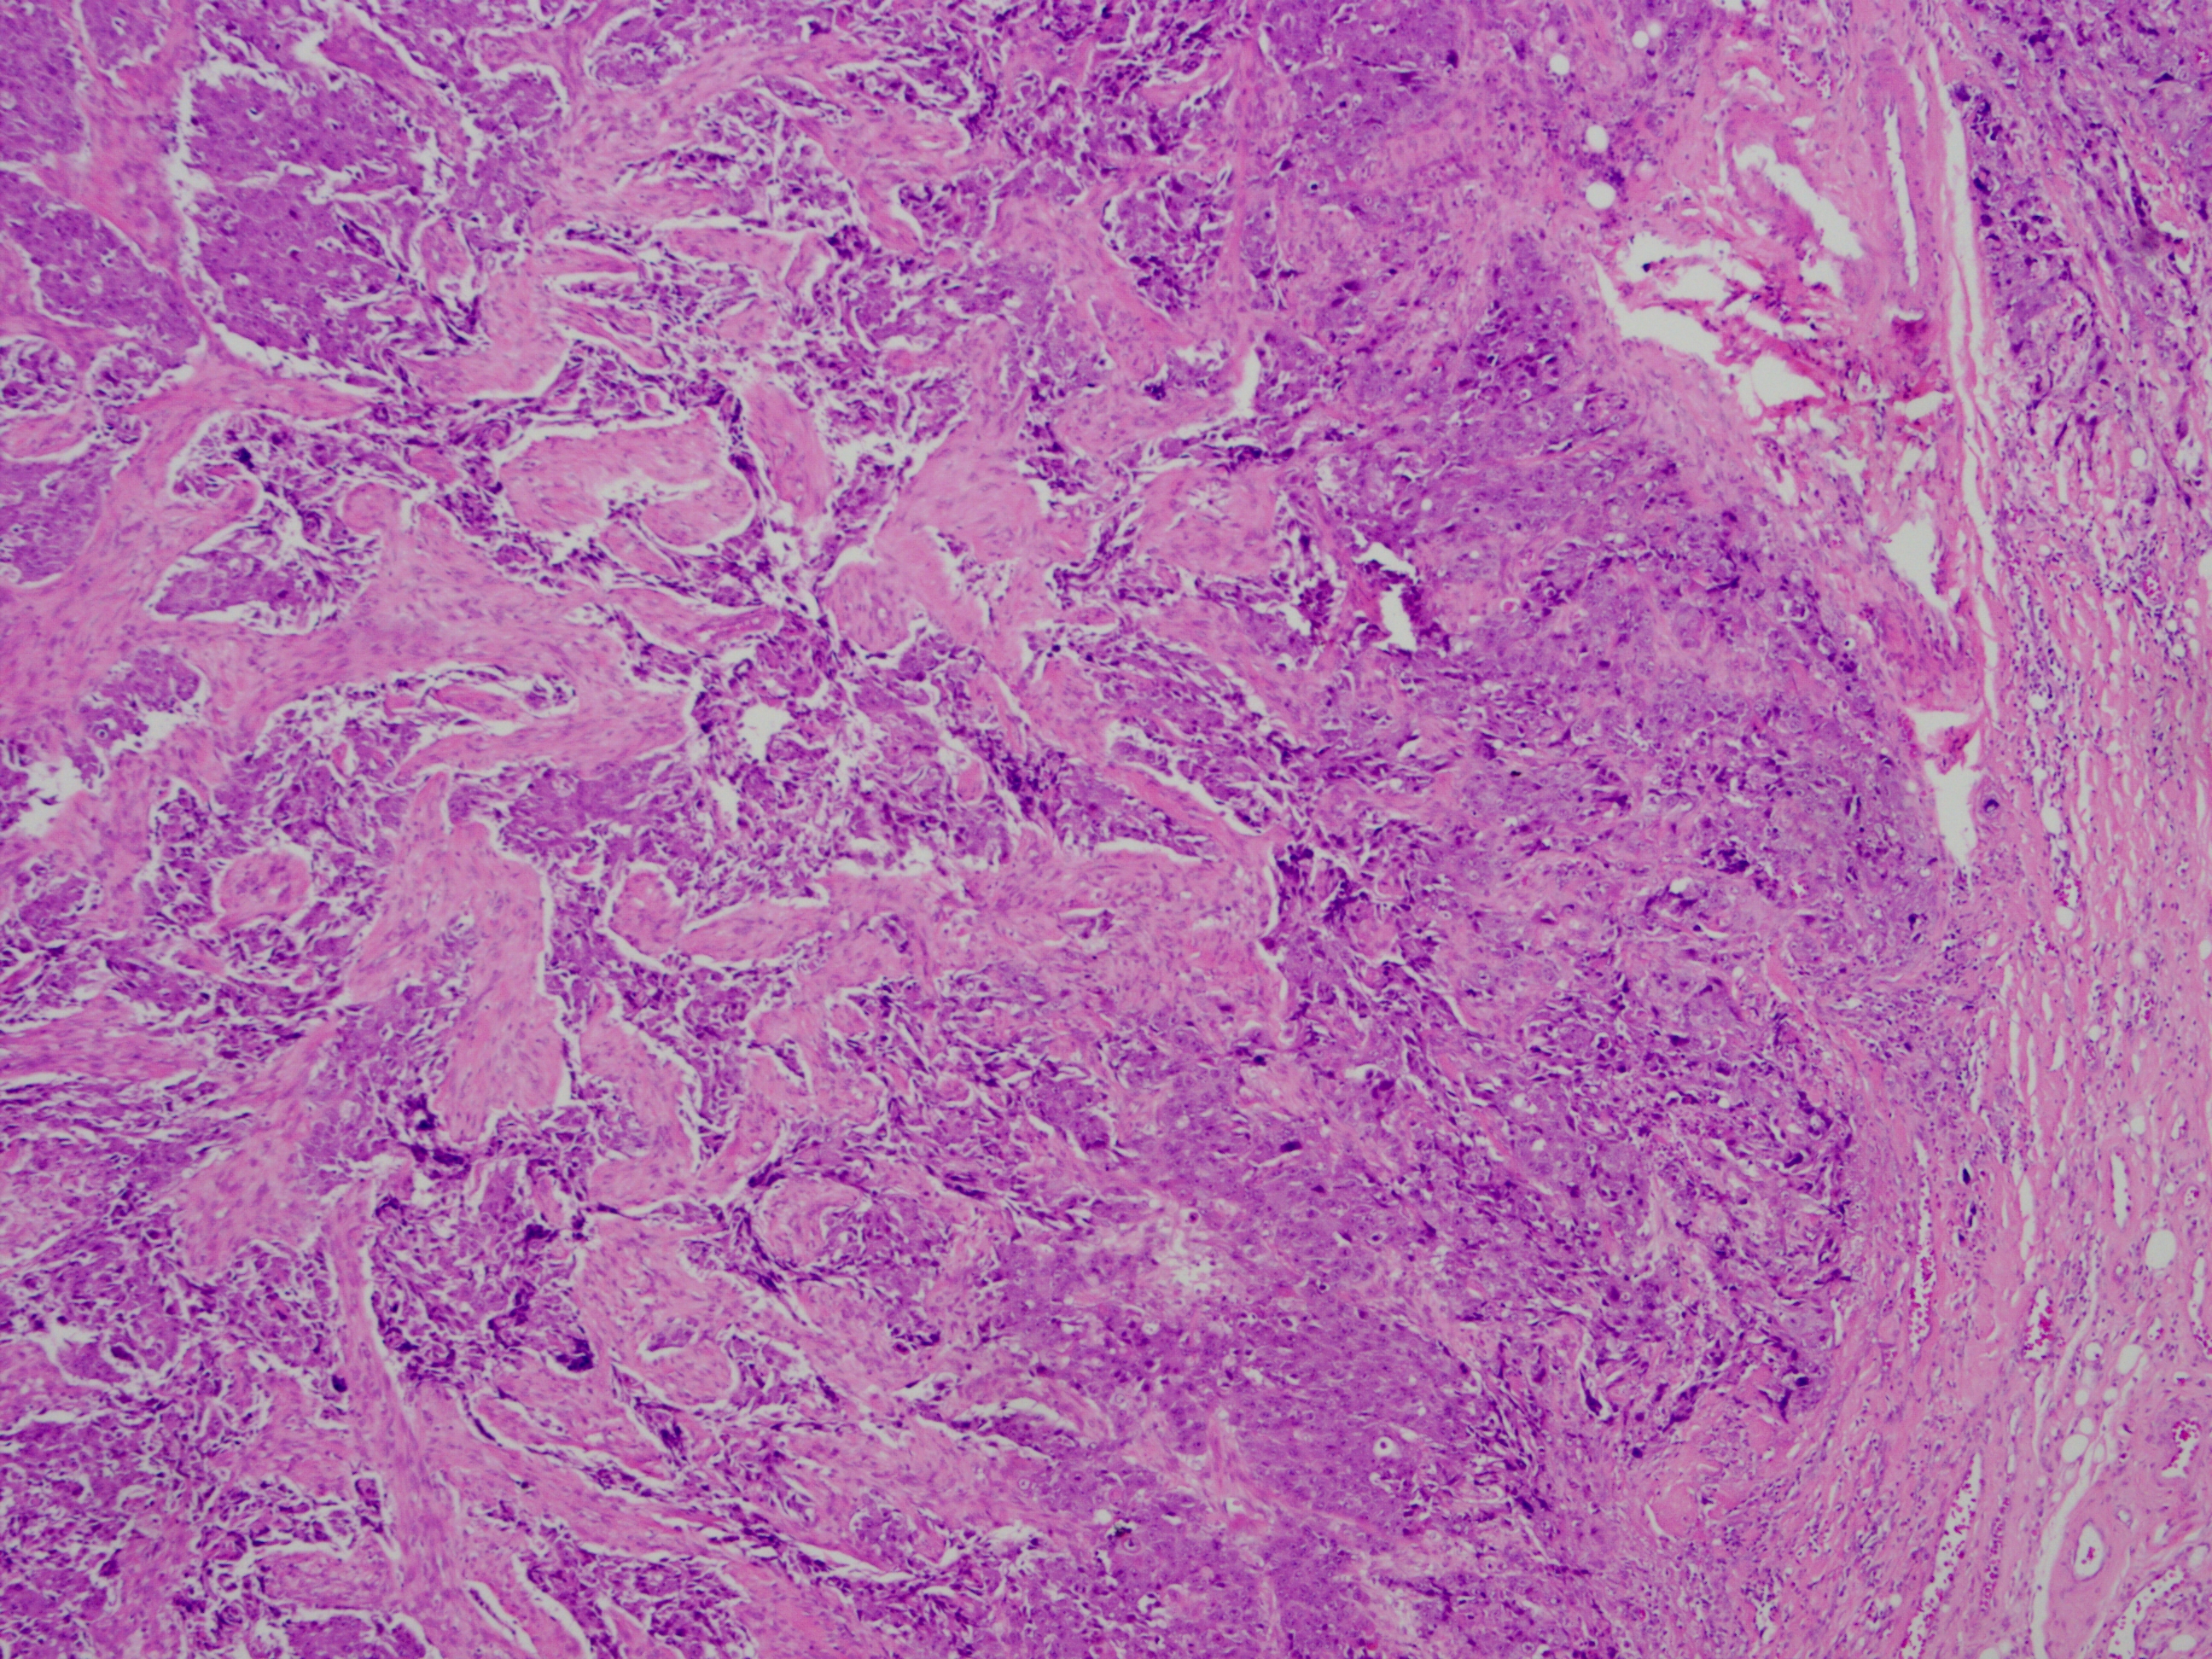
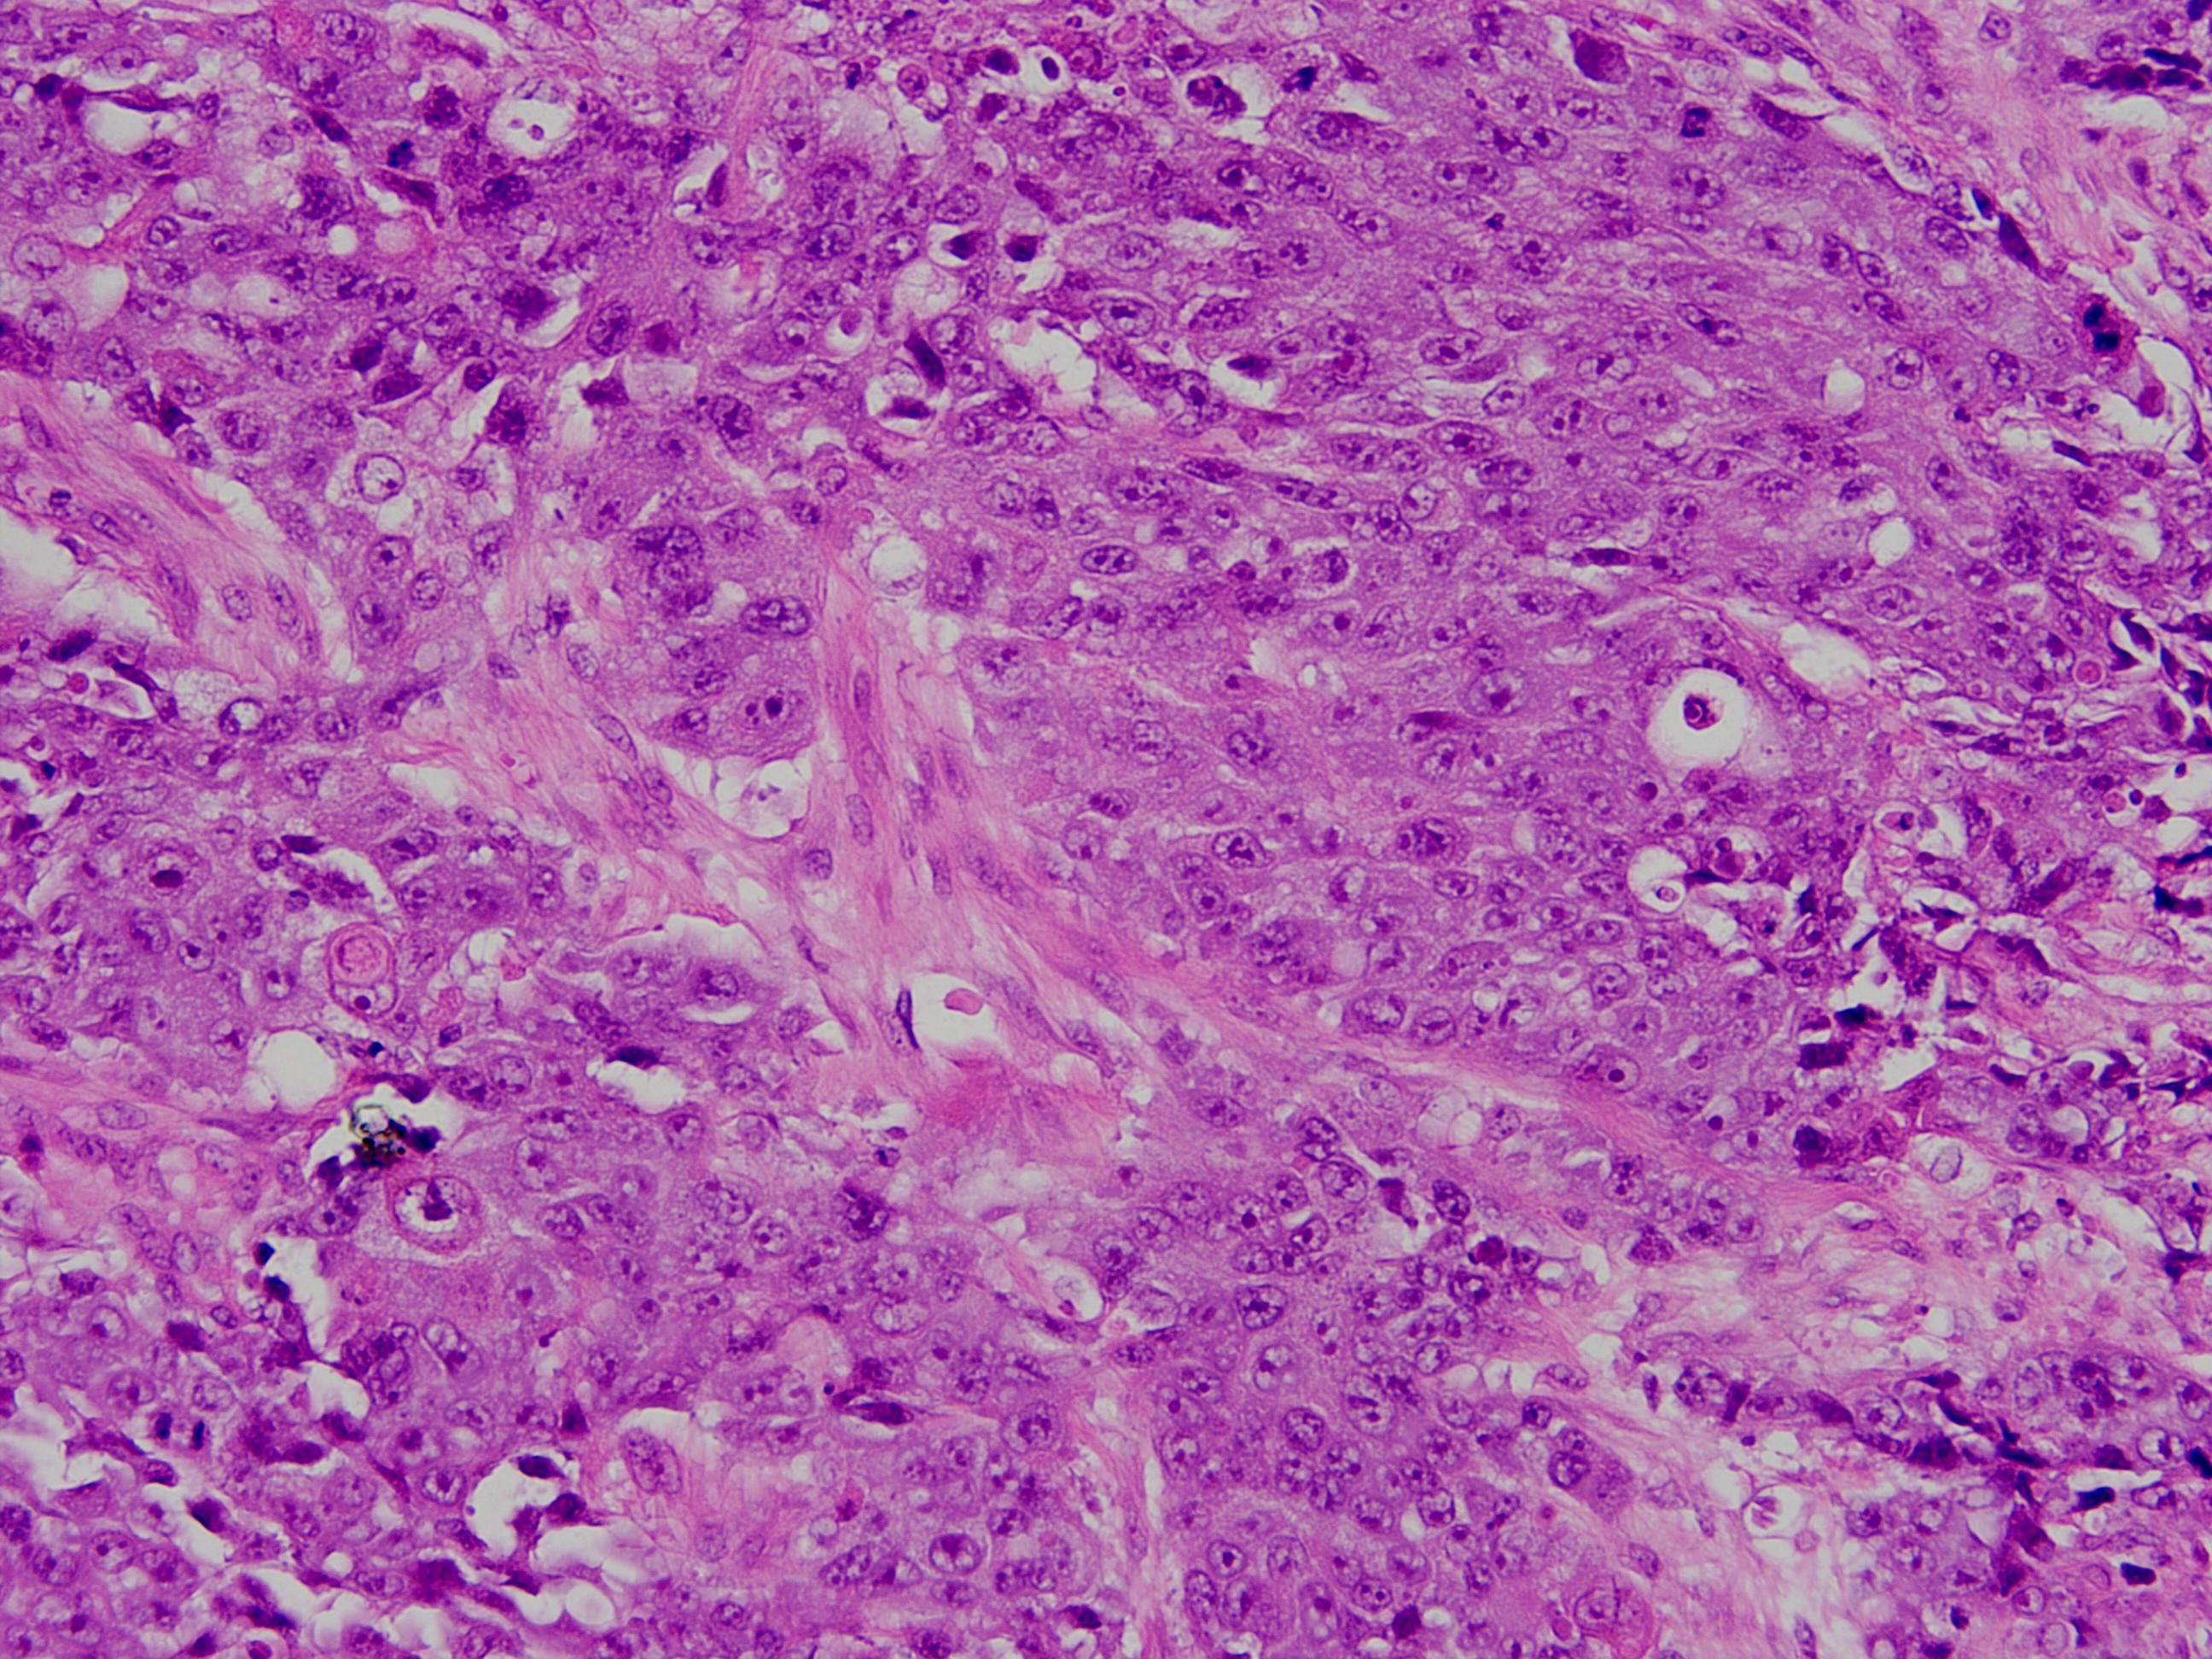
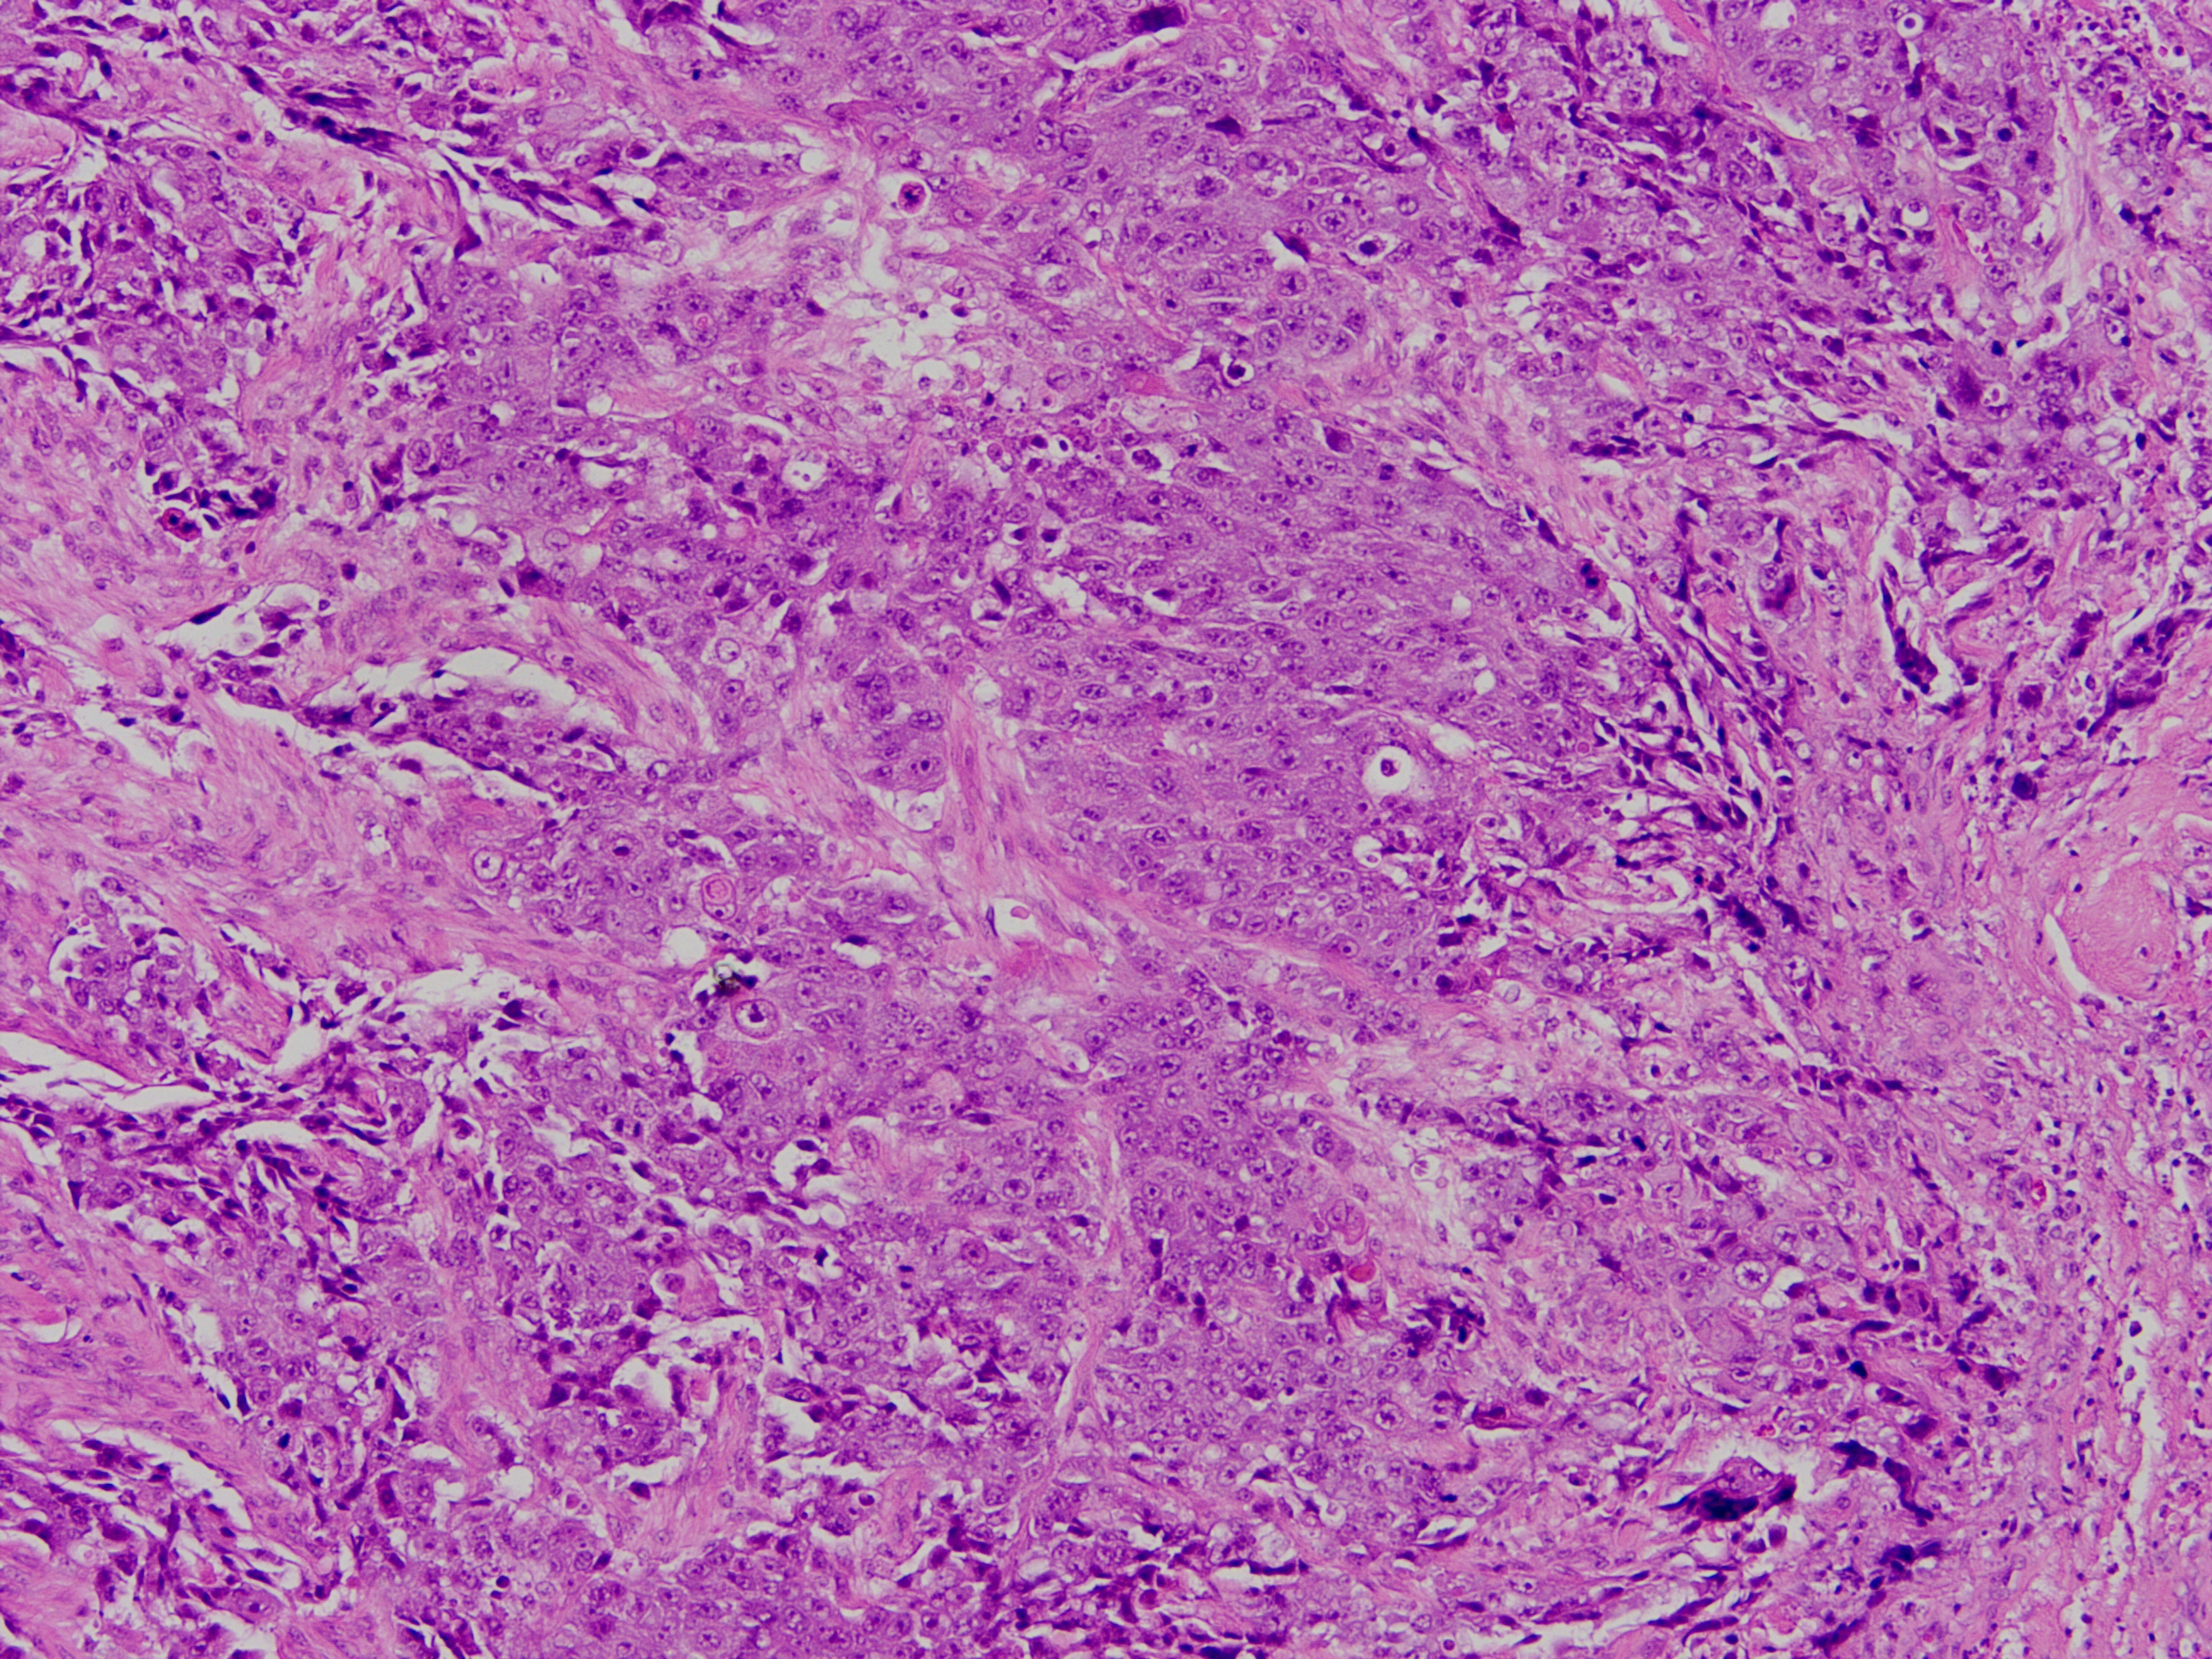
H&E section from the gingiva or jaw showing the central part of the tumor using 4x, 20x and 10x objectives, in that order.
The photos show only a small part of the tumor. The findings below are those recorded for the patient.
Diagnosis: squamous cell carcinoma
Tumor differentiation: poorly differentiated
Vascular invasion: yes
Perineural invasion: none recorded
Lymph node metastasis: none recorded
Resection margin: negative